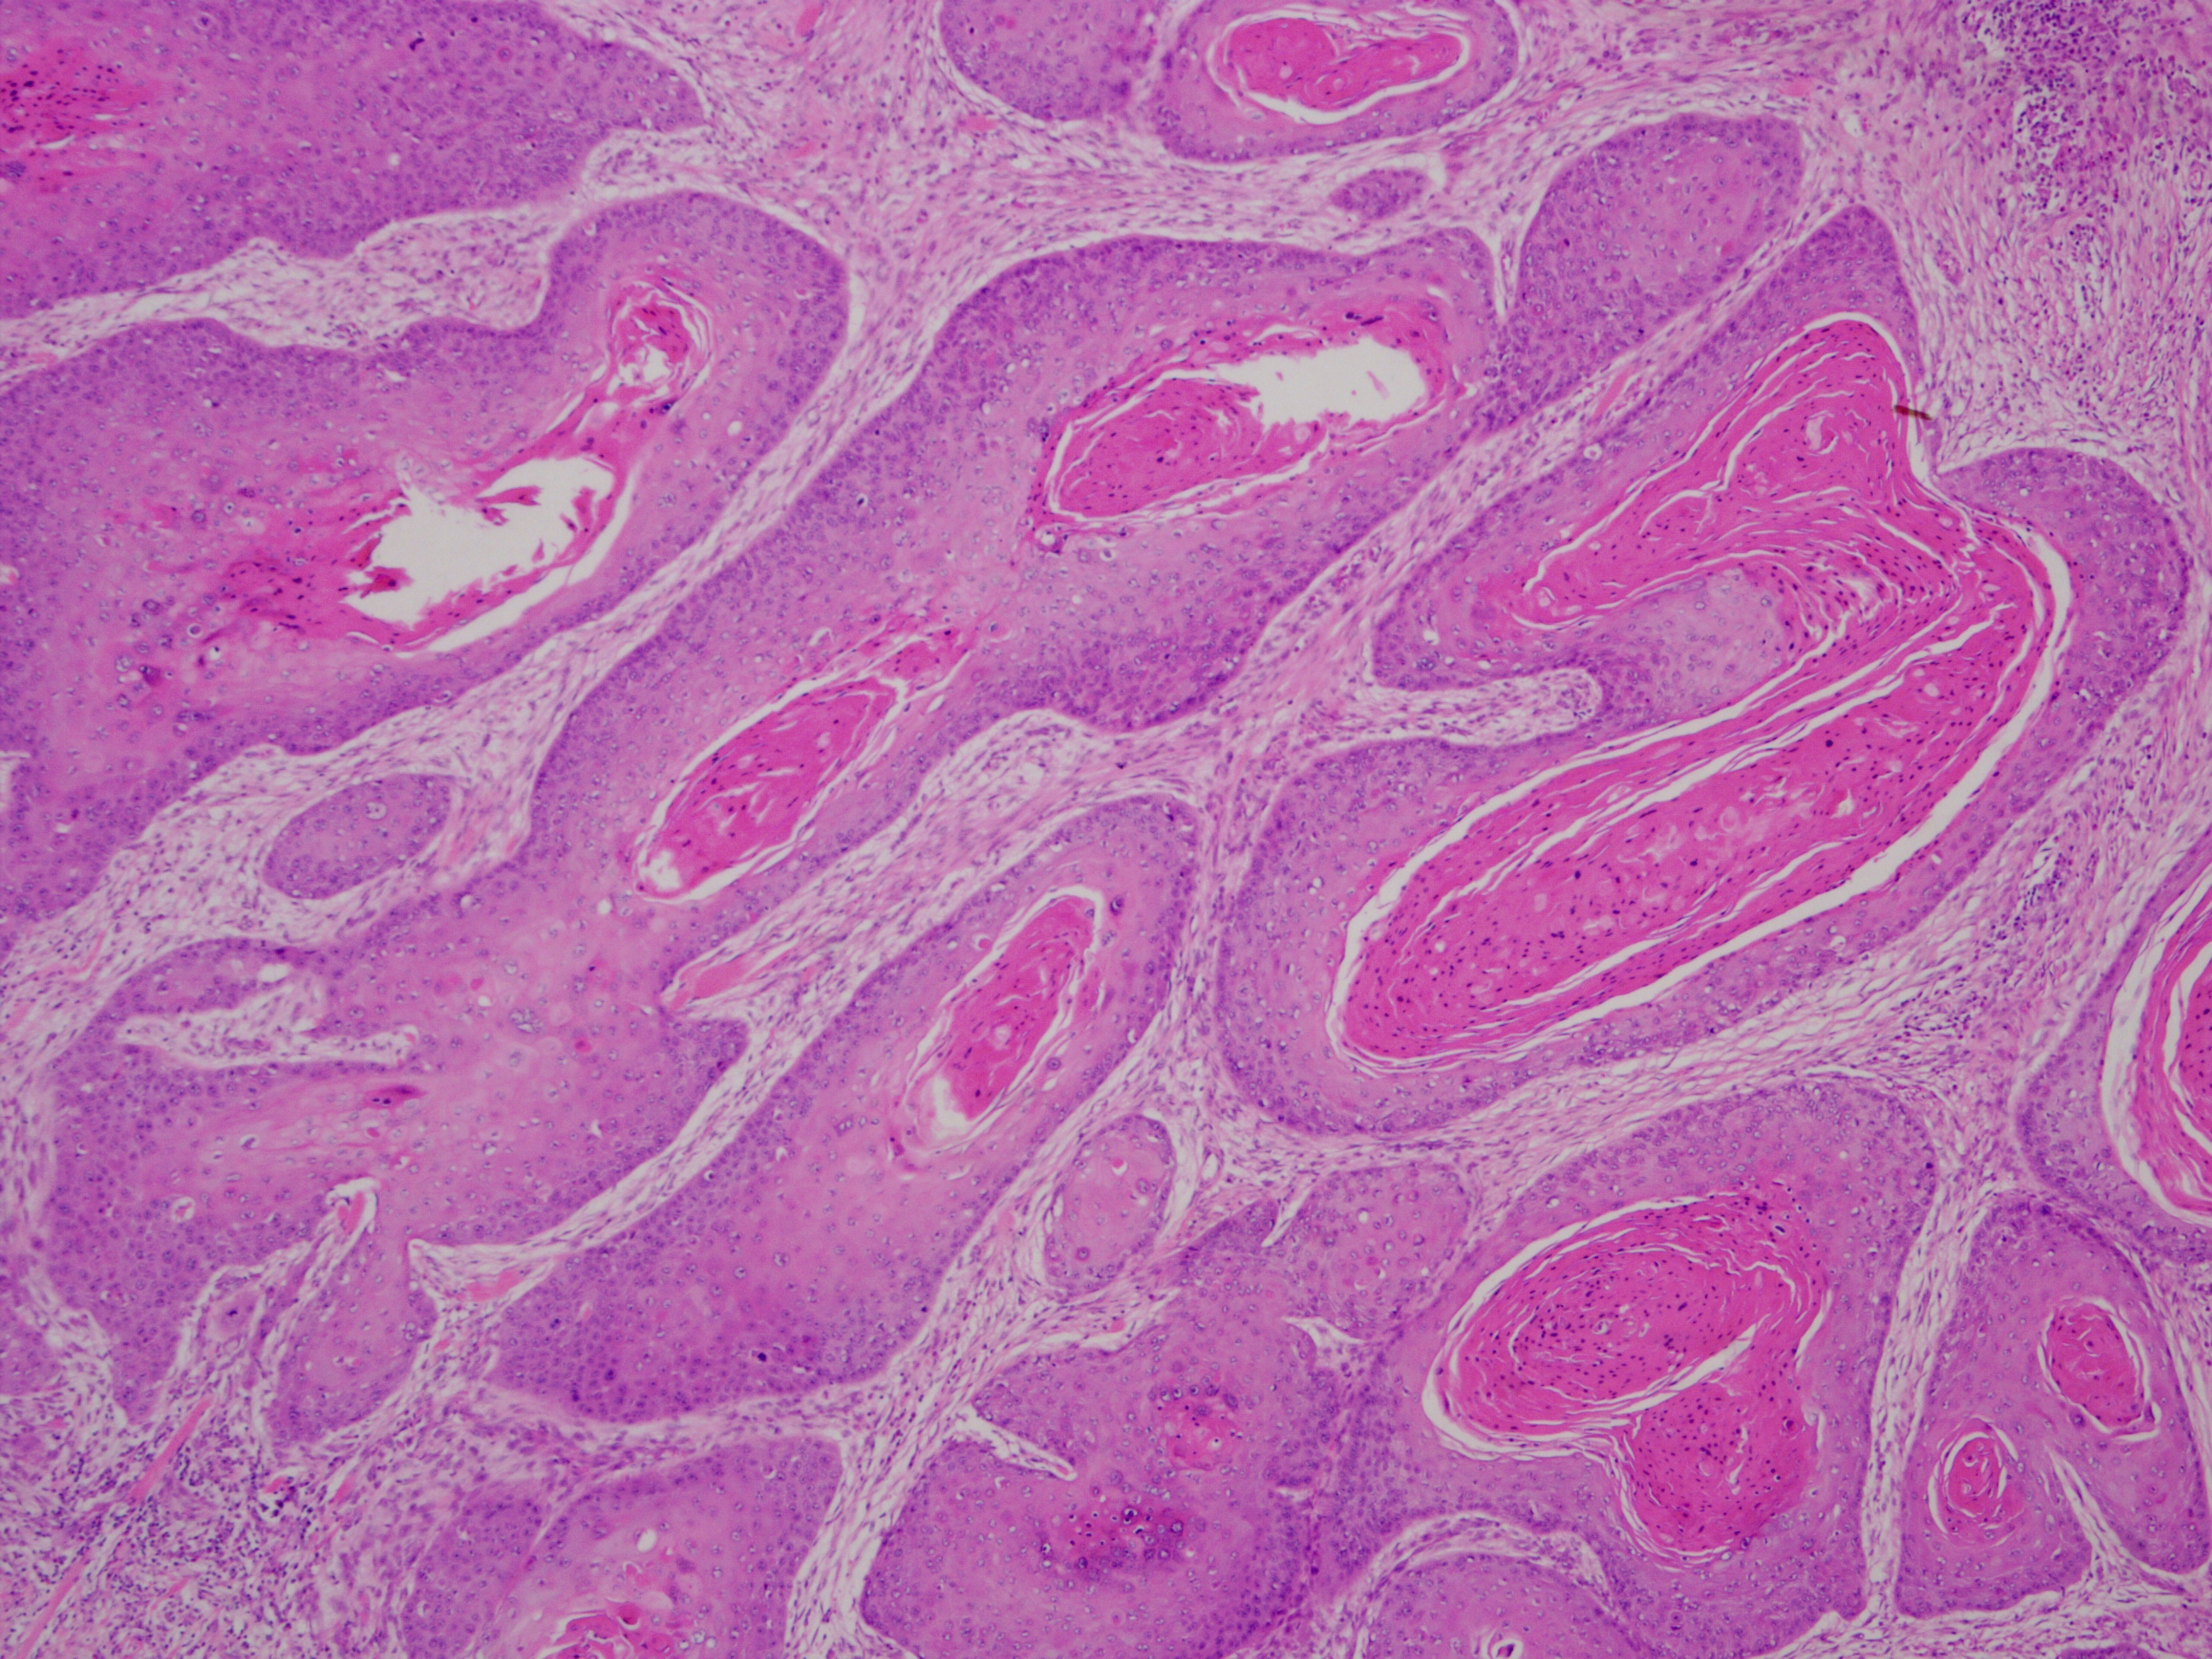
Figure 1. H&E, 4x objective.
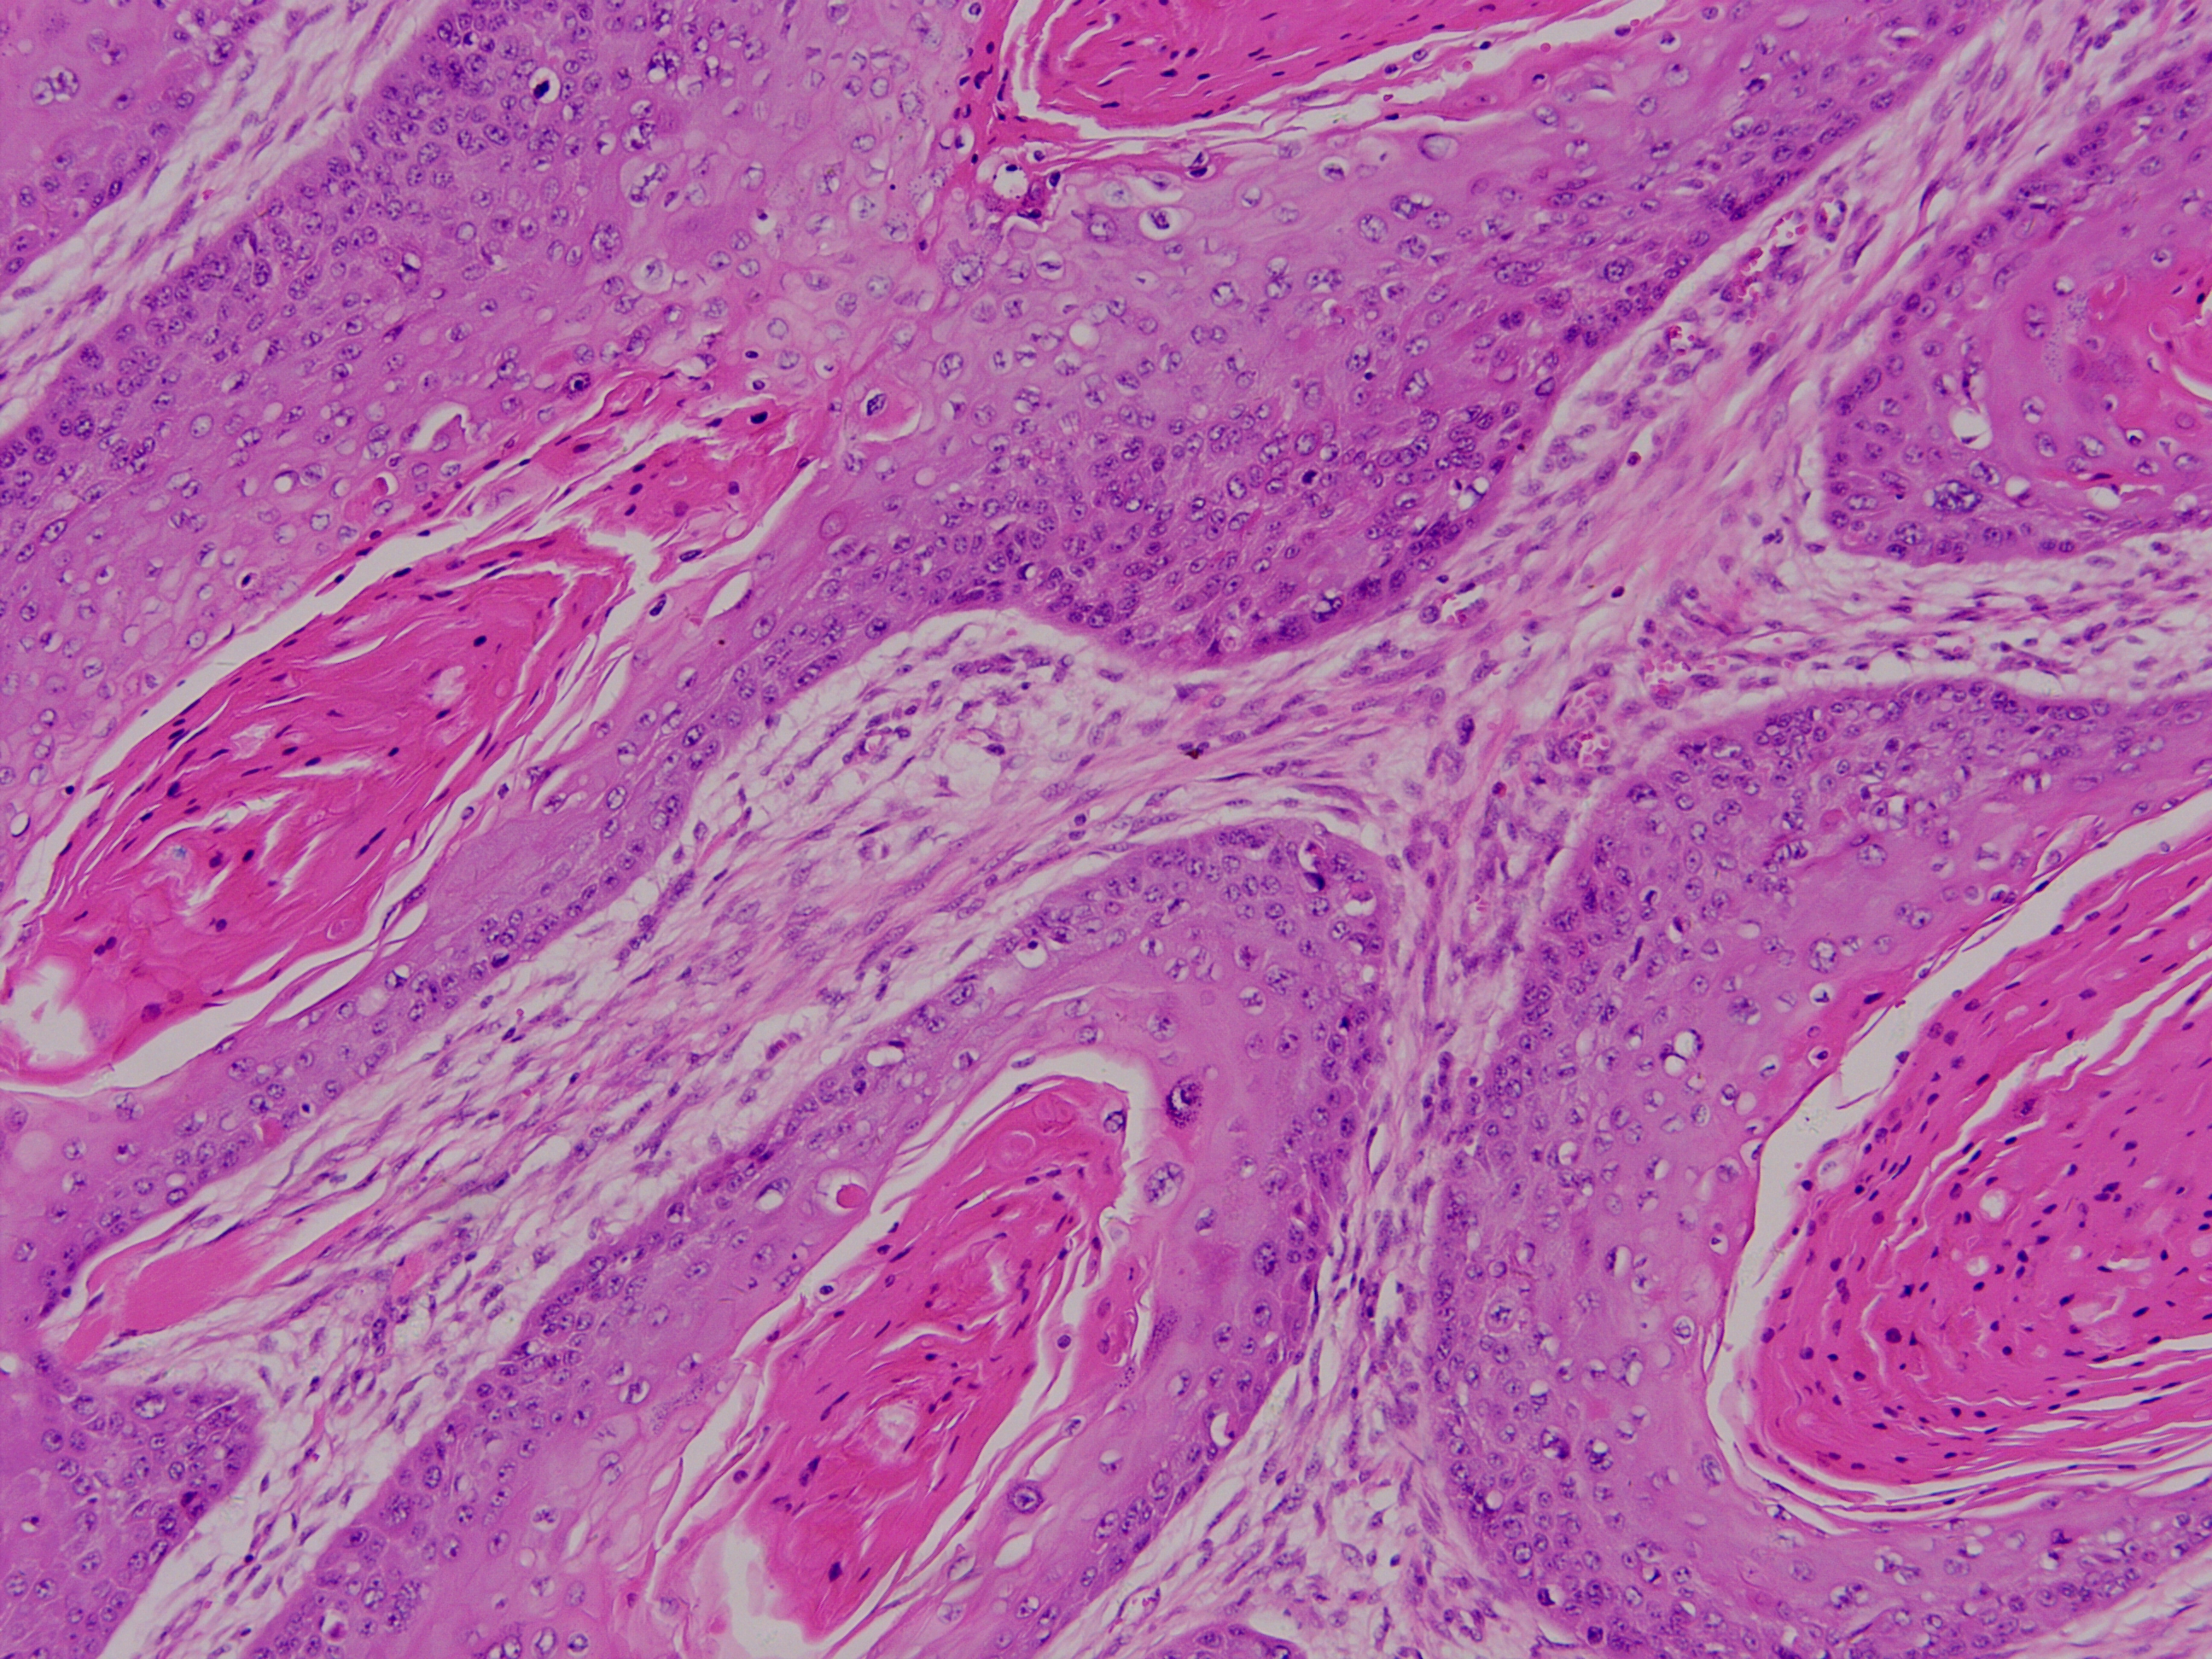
Figure 2. H&E, 10x objective.
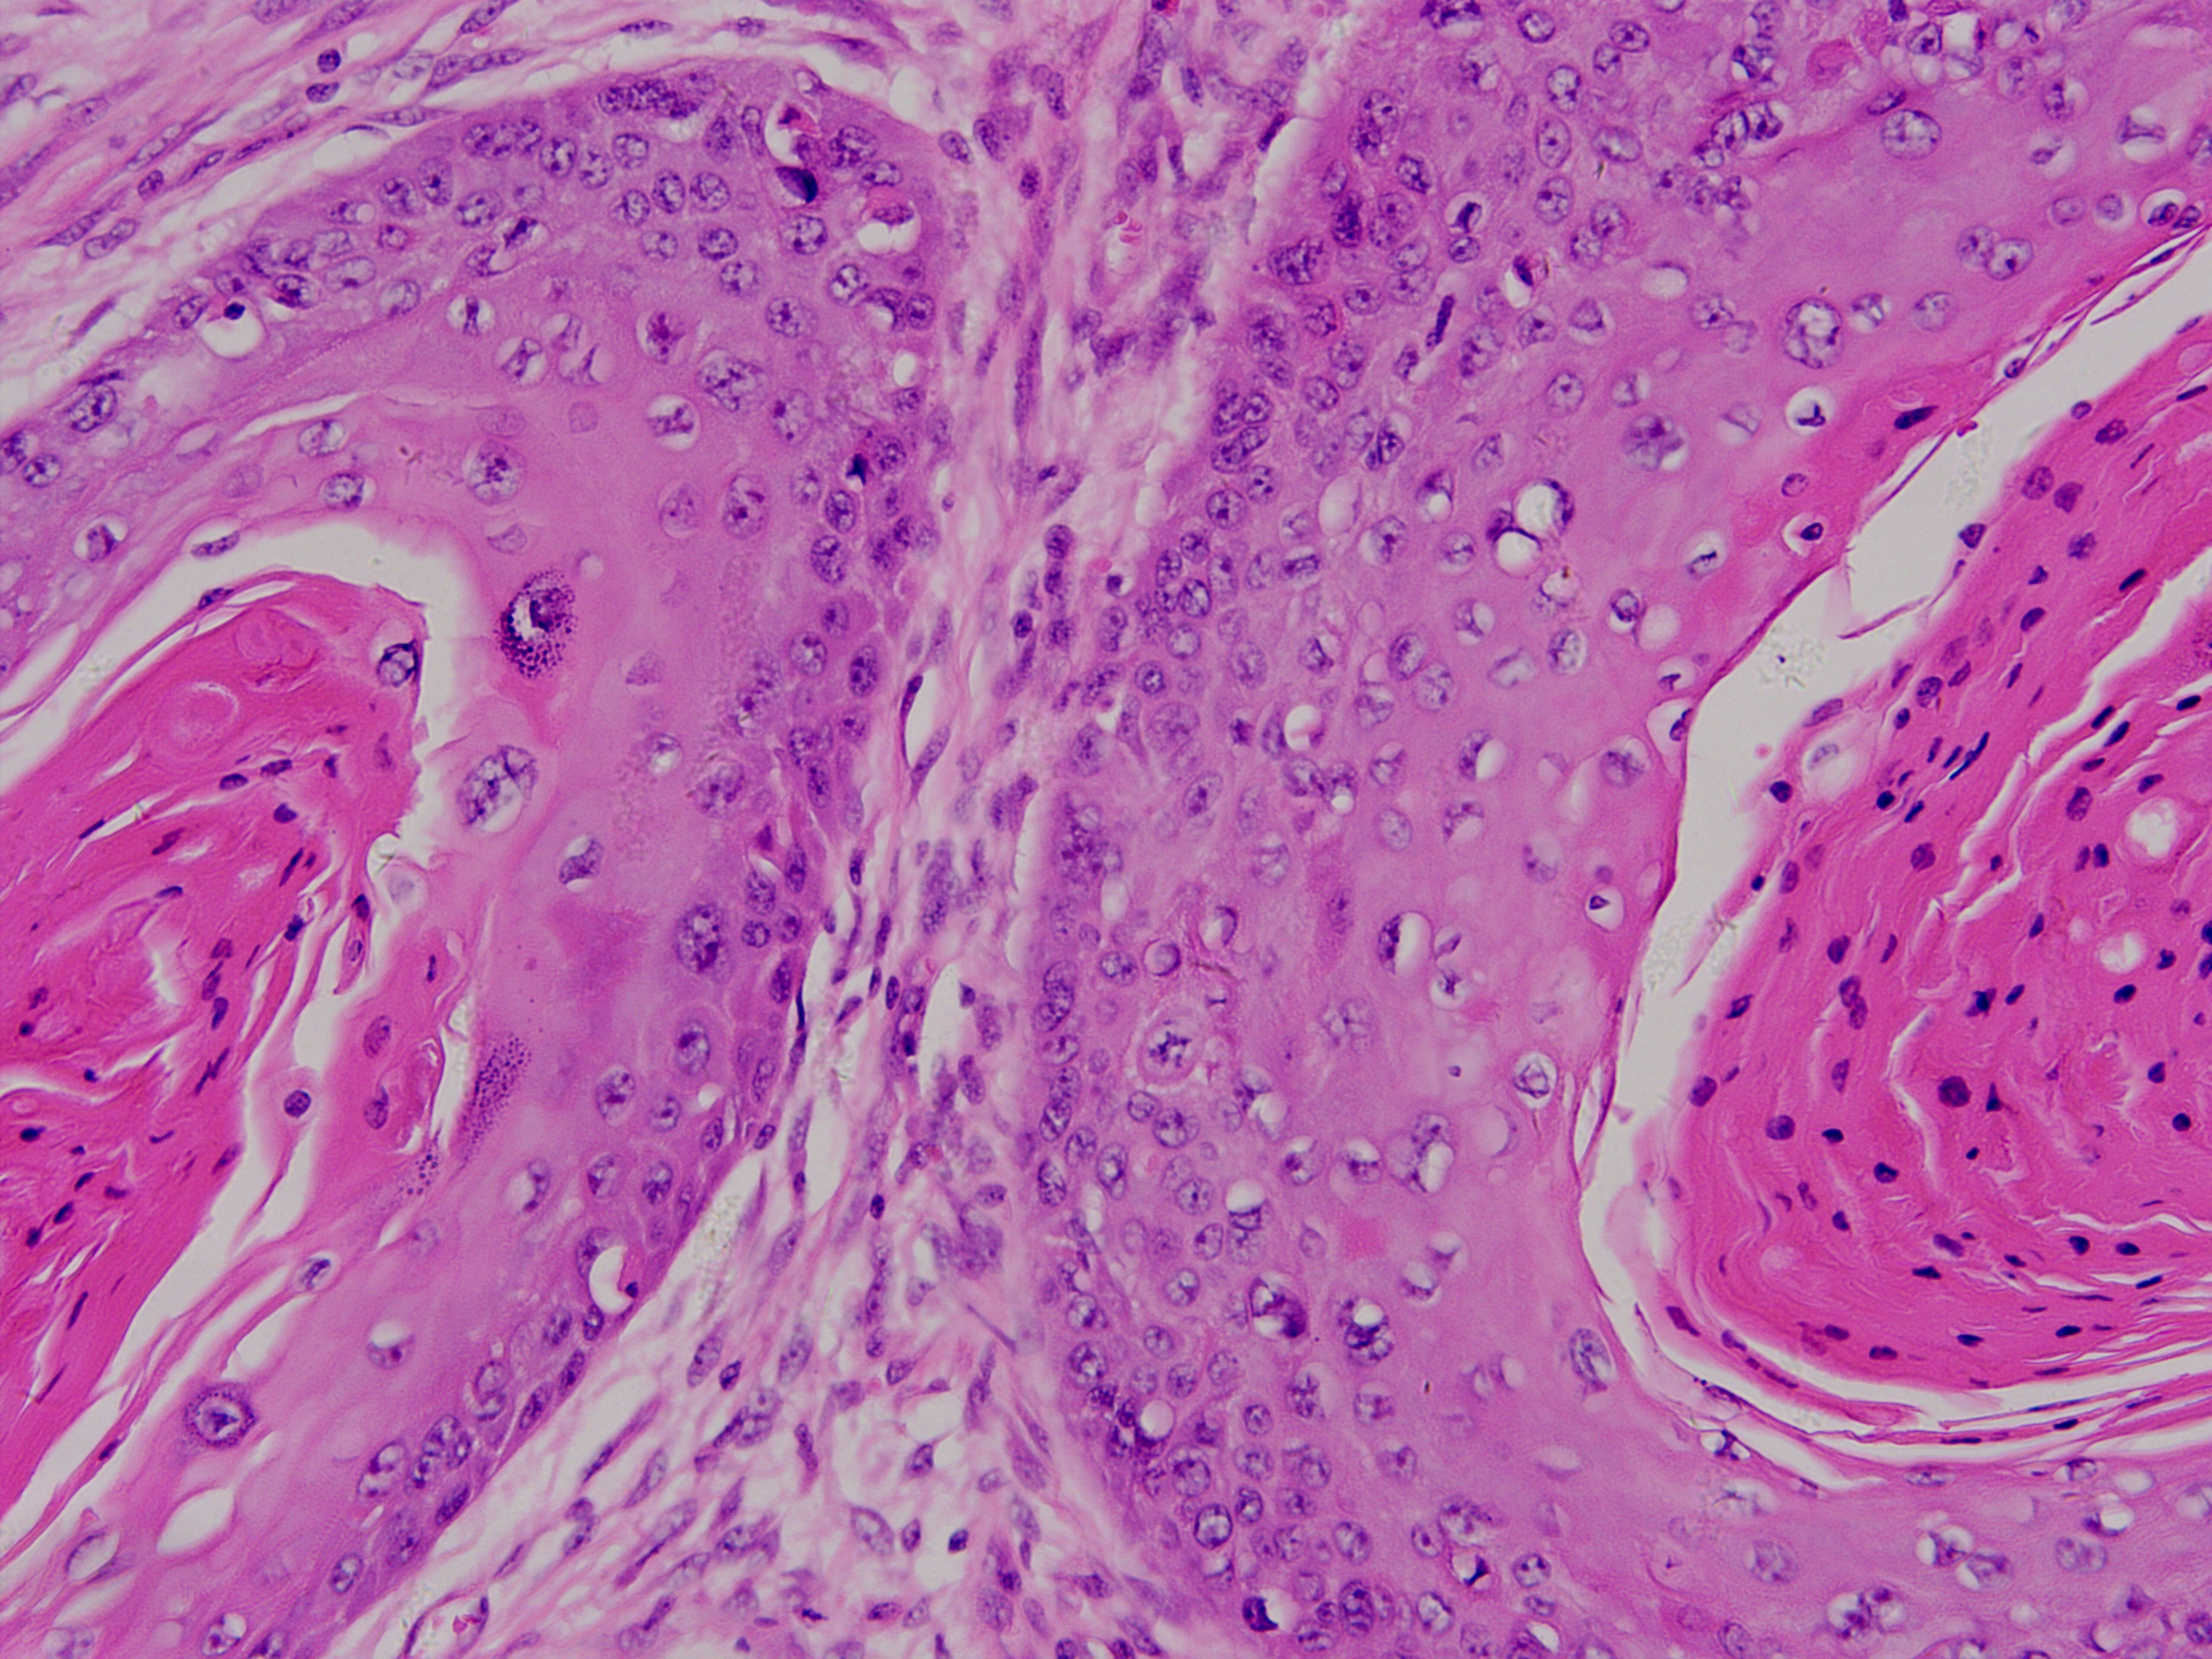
Figure 3. H&E, 20x objective.
Light microscopy, hematoxylin and eosin stain, tissue from the inner cheek. In view is the tumor.
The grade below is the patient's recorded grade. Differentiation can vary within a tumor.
The patient's tumor was reported as squamous cell carcinoma (SCC), well differentiated.